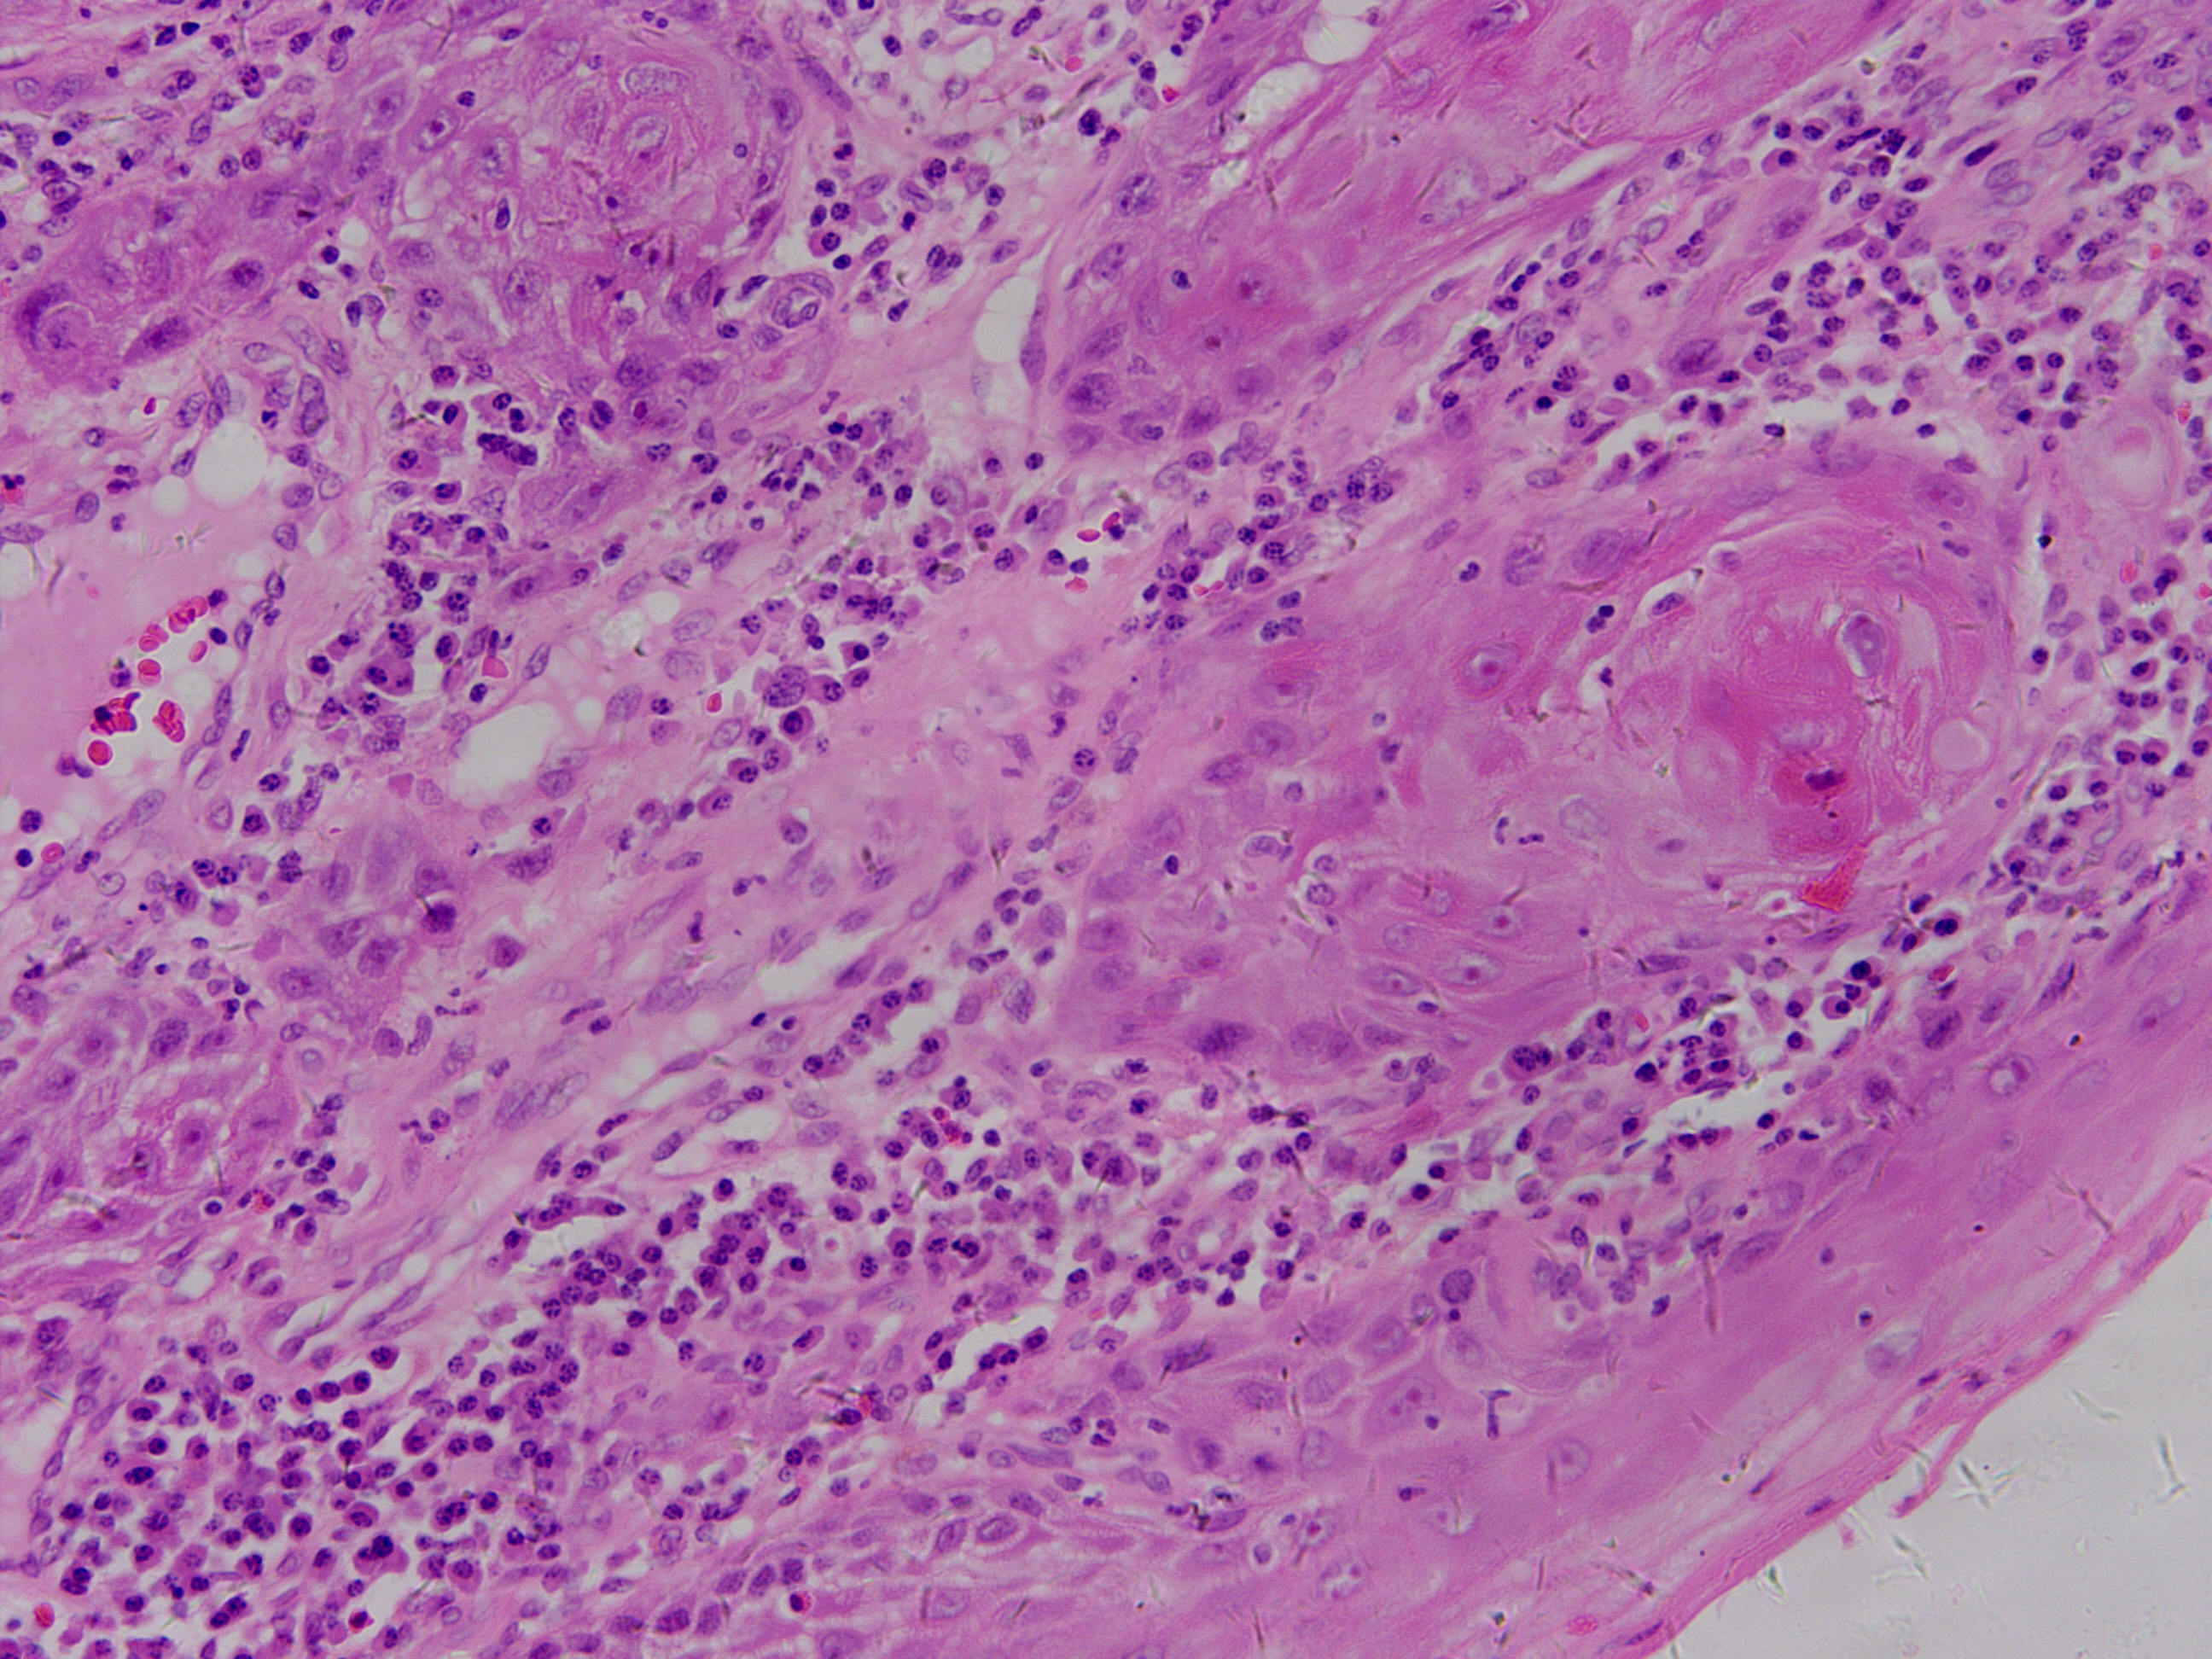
Above: 20× objective.
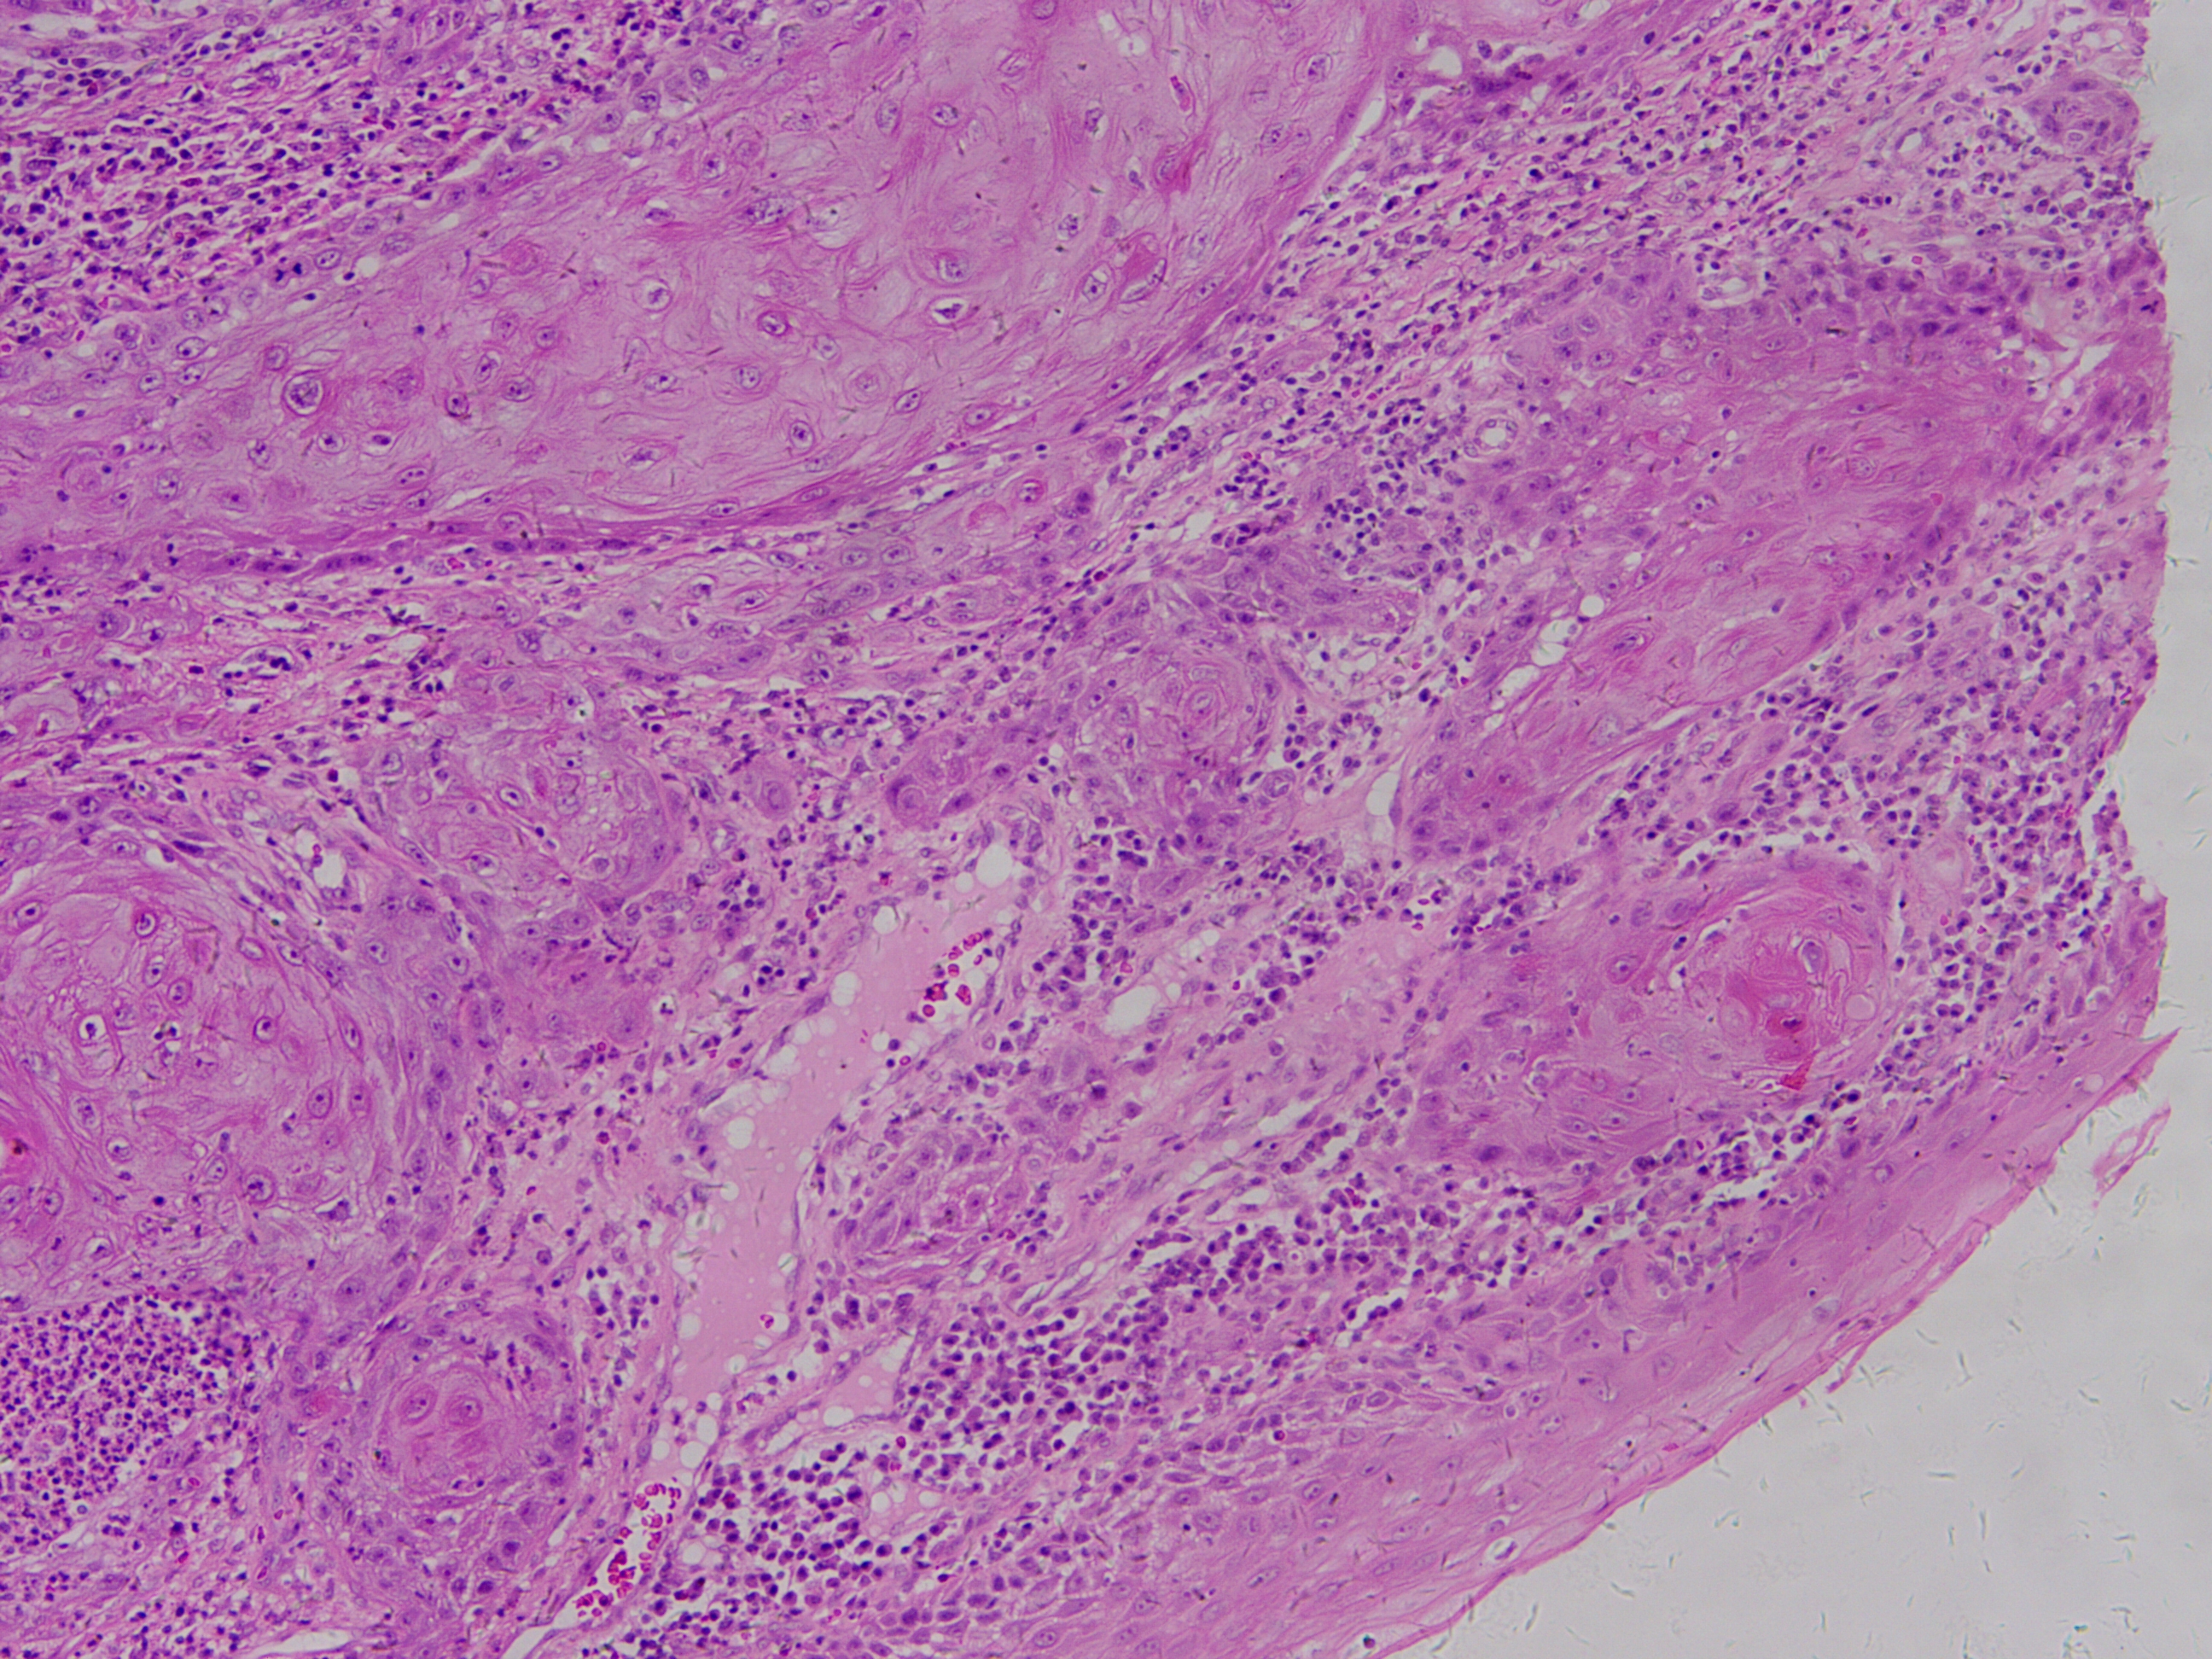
Above: 10× objective.
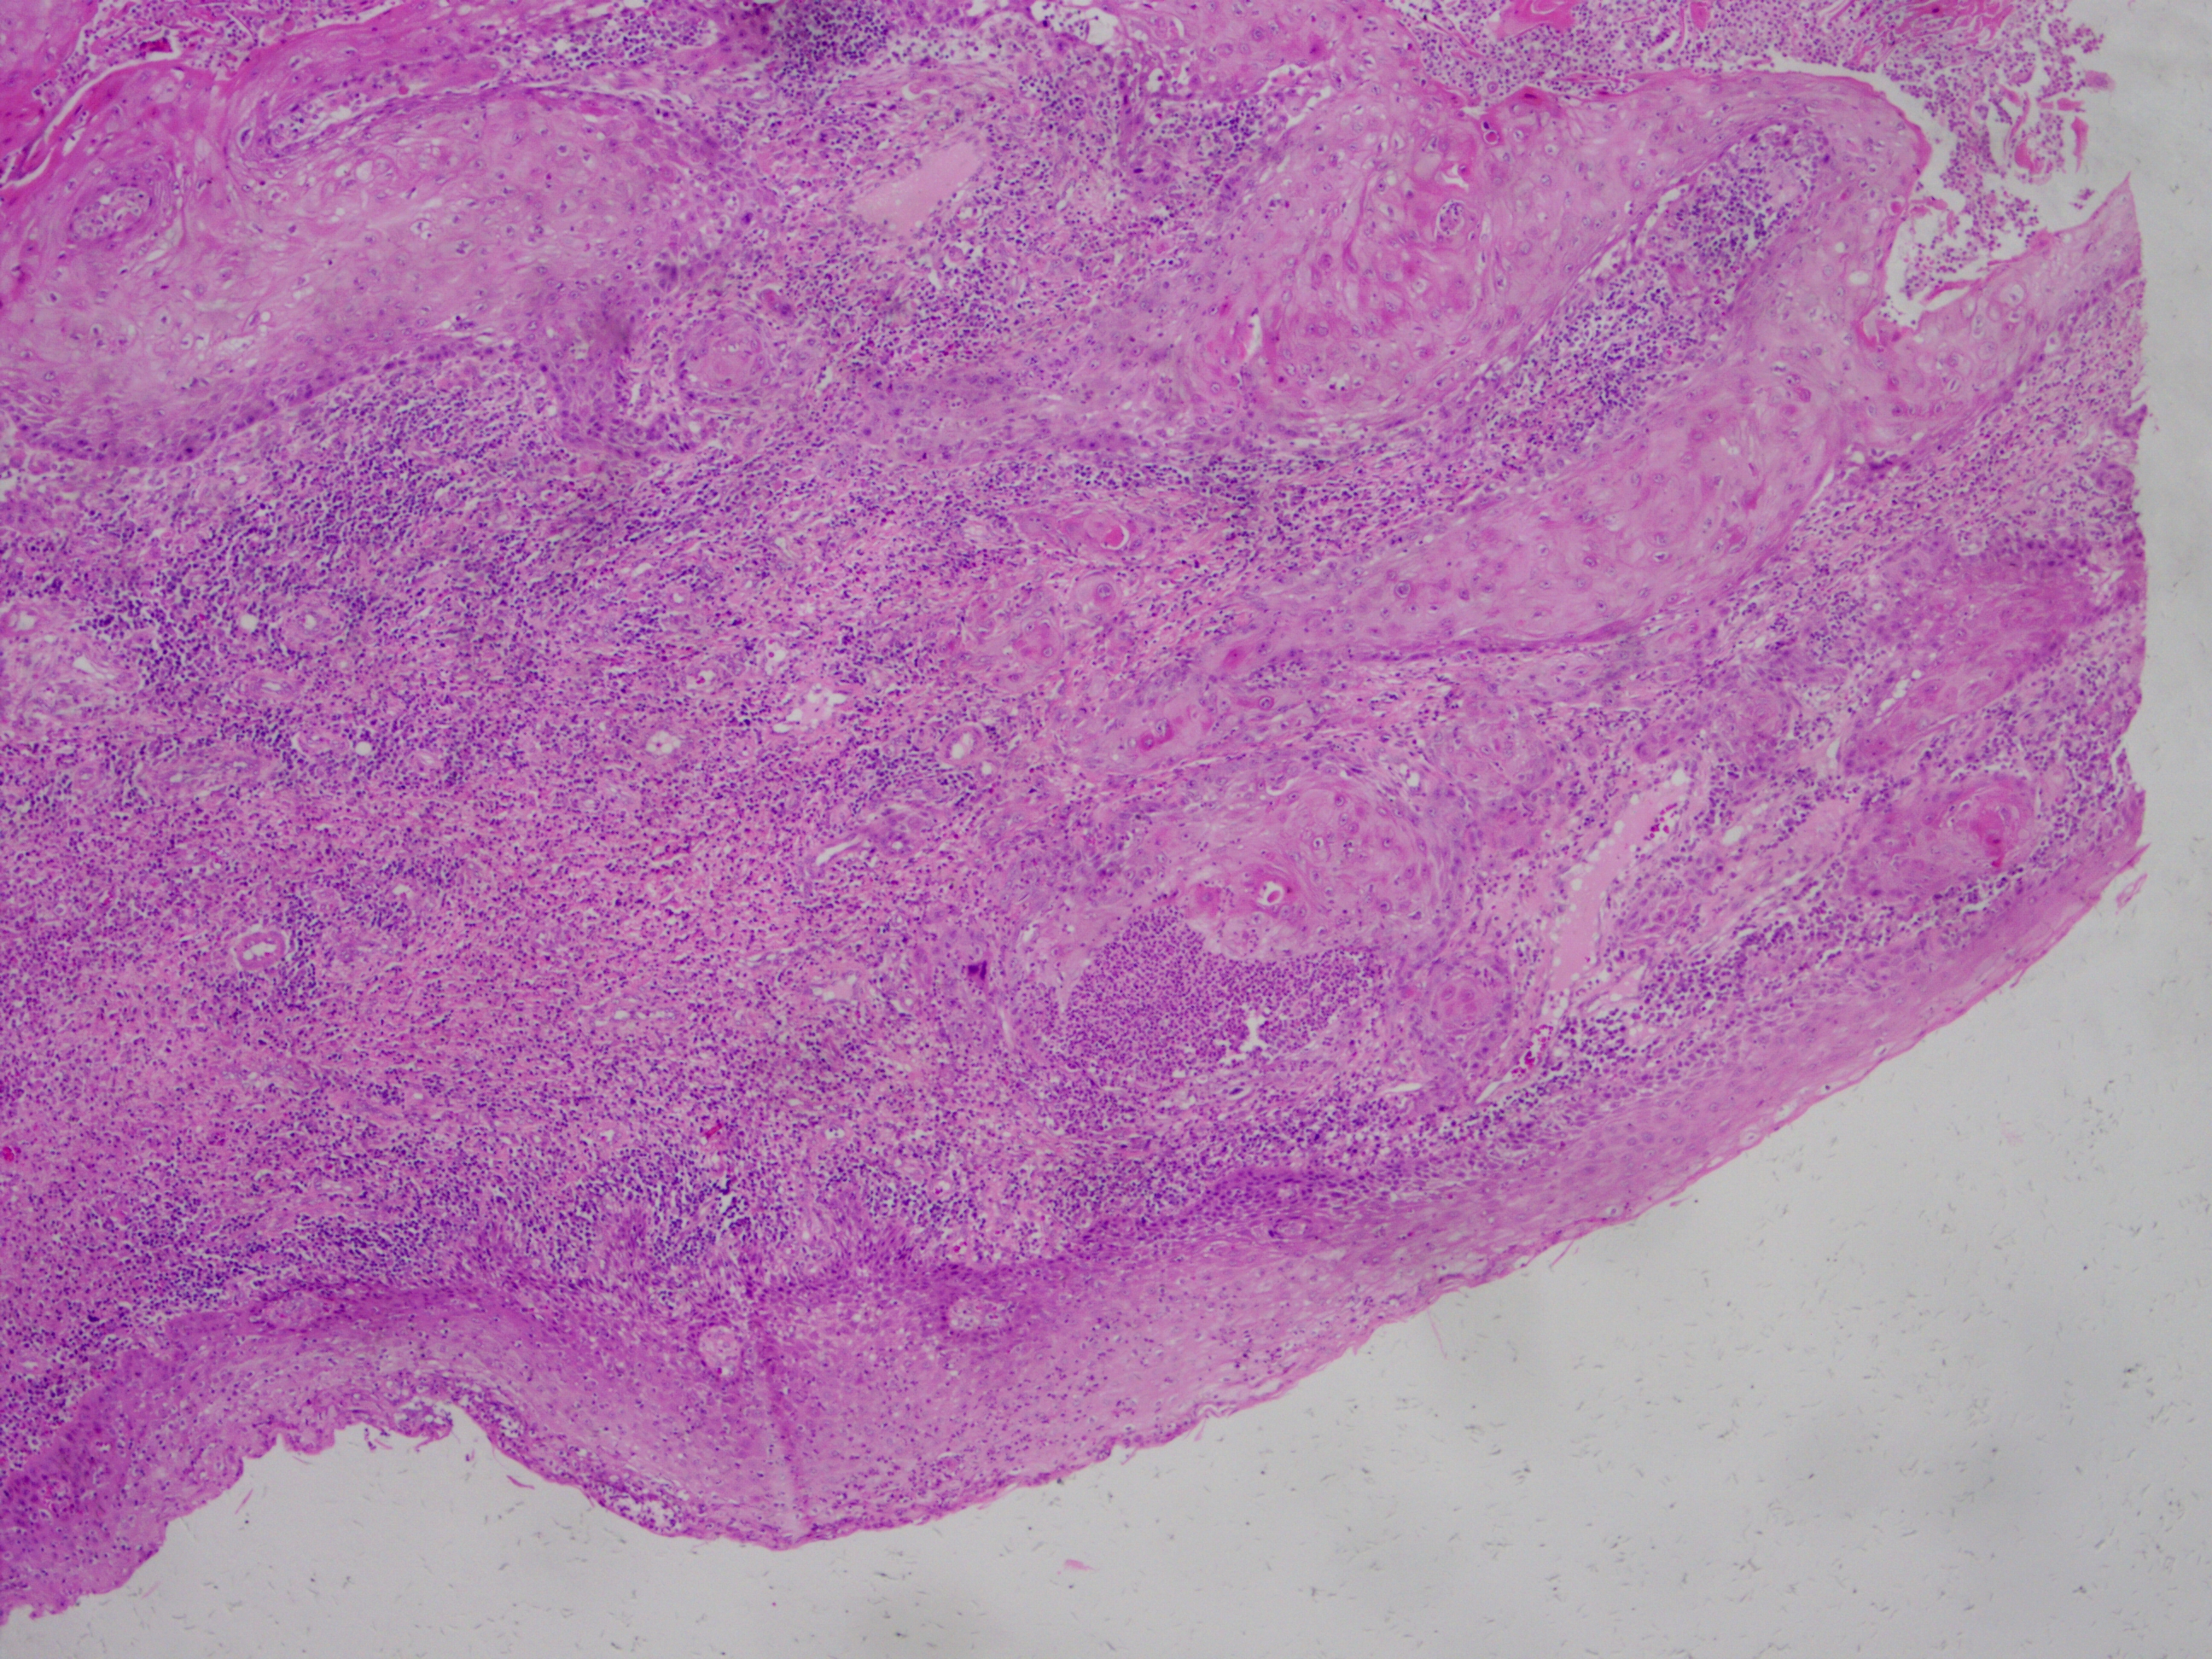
Above: 4× objective.
Histology of a lesion of the tongue (H&E). The pathologist photographed the tumor.
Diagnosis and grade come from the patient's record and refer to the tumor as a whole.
Diagnosis: oral squamous cell carcinoma
Differentiation: well differentiated